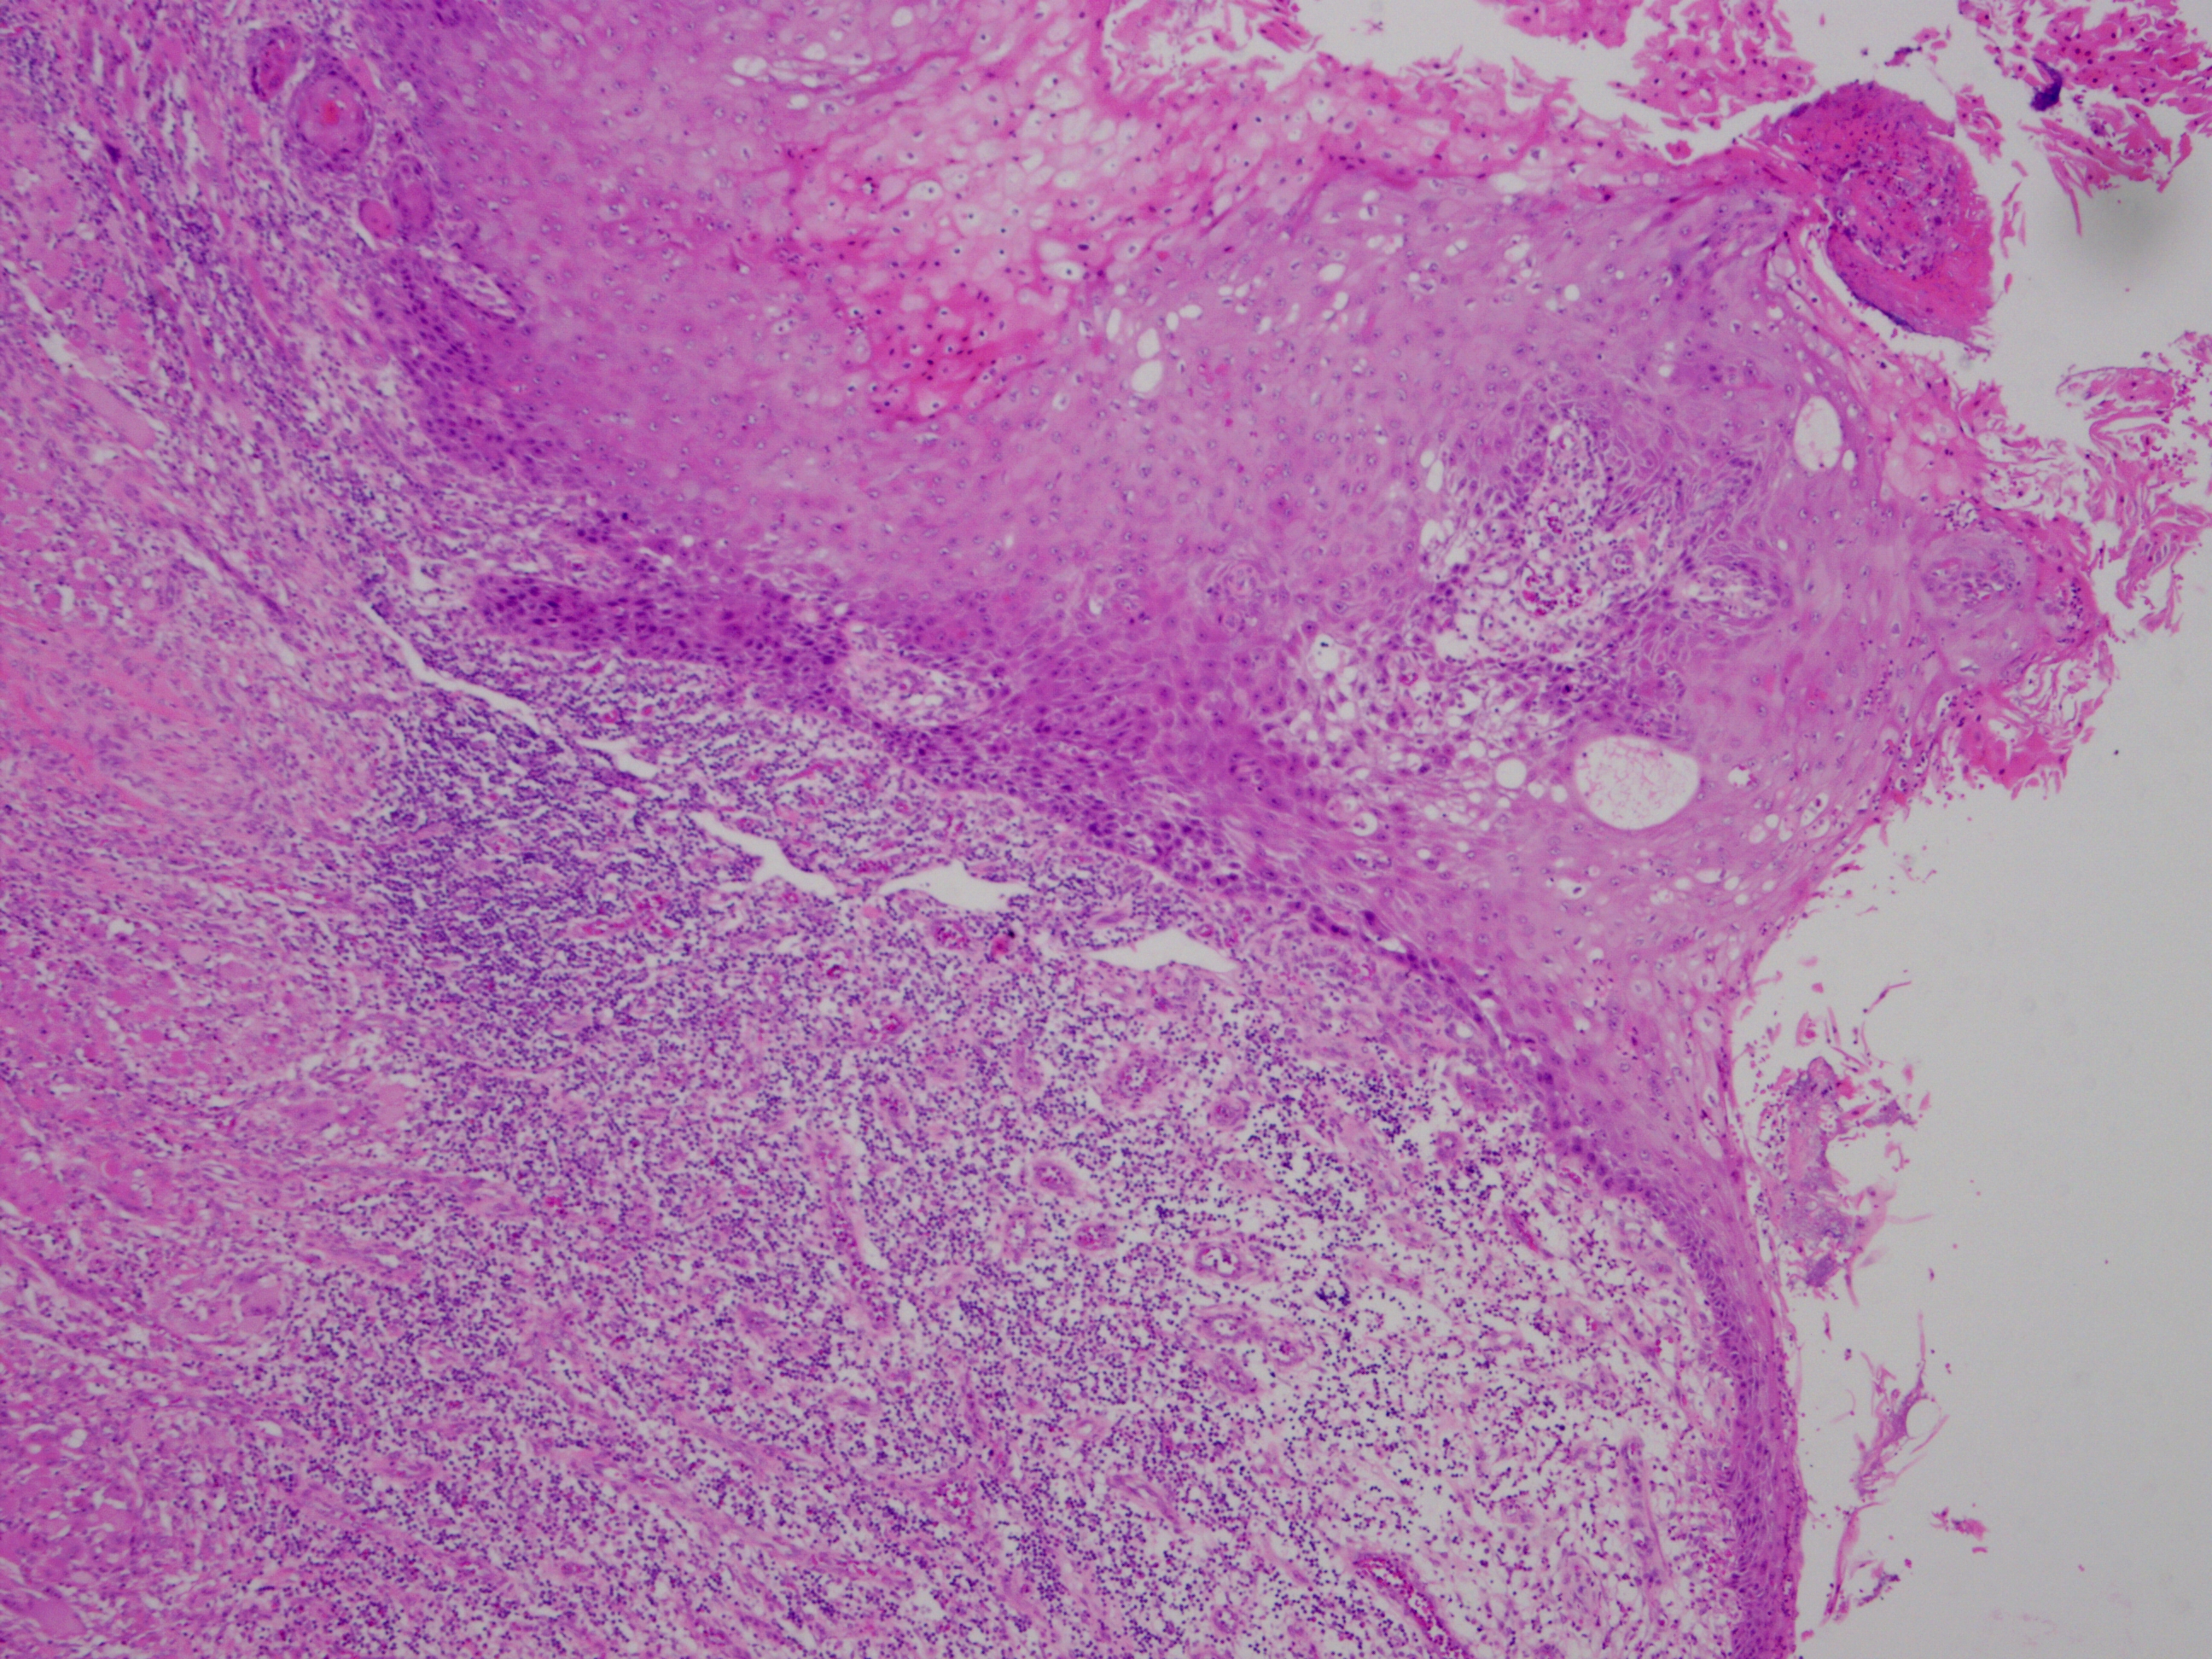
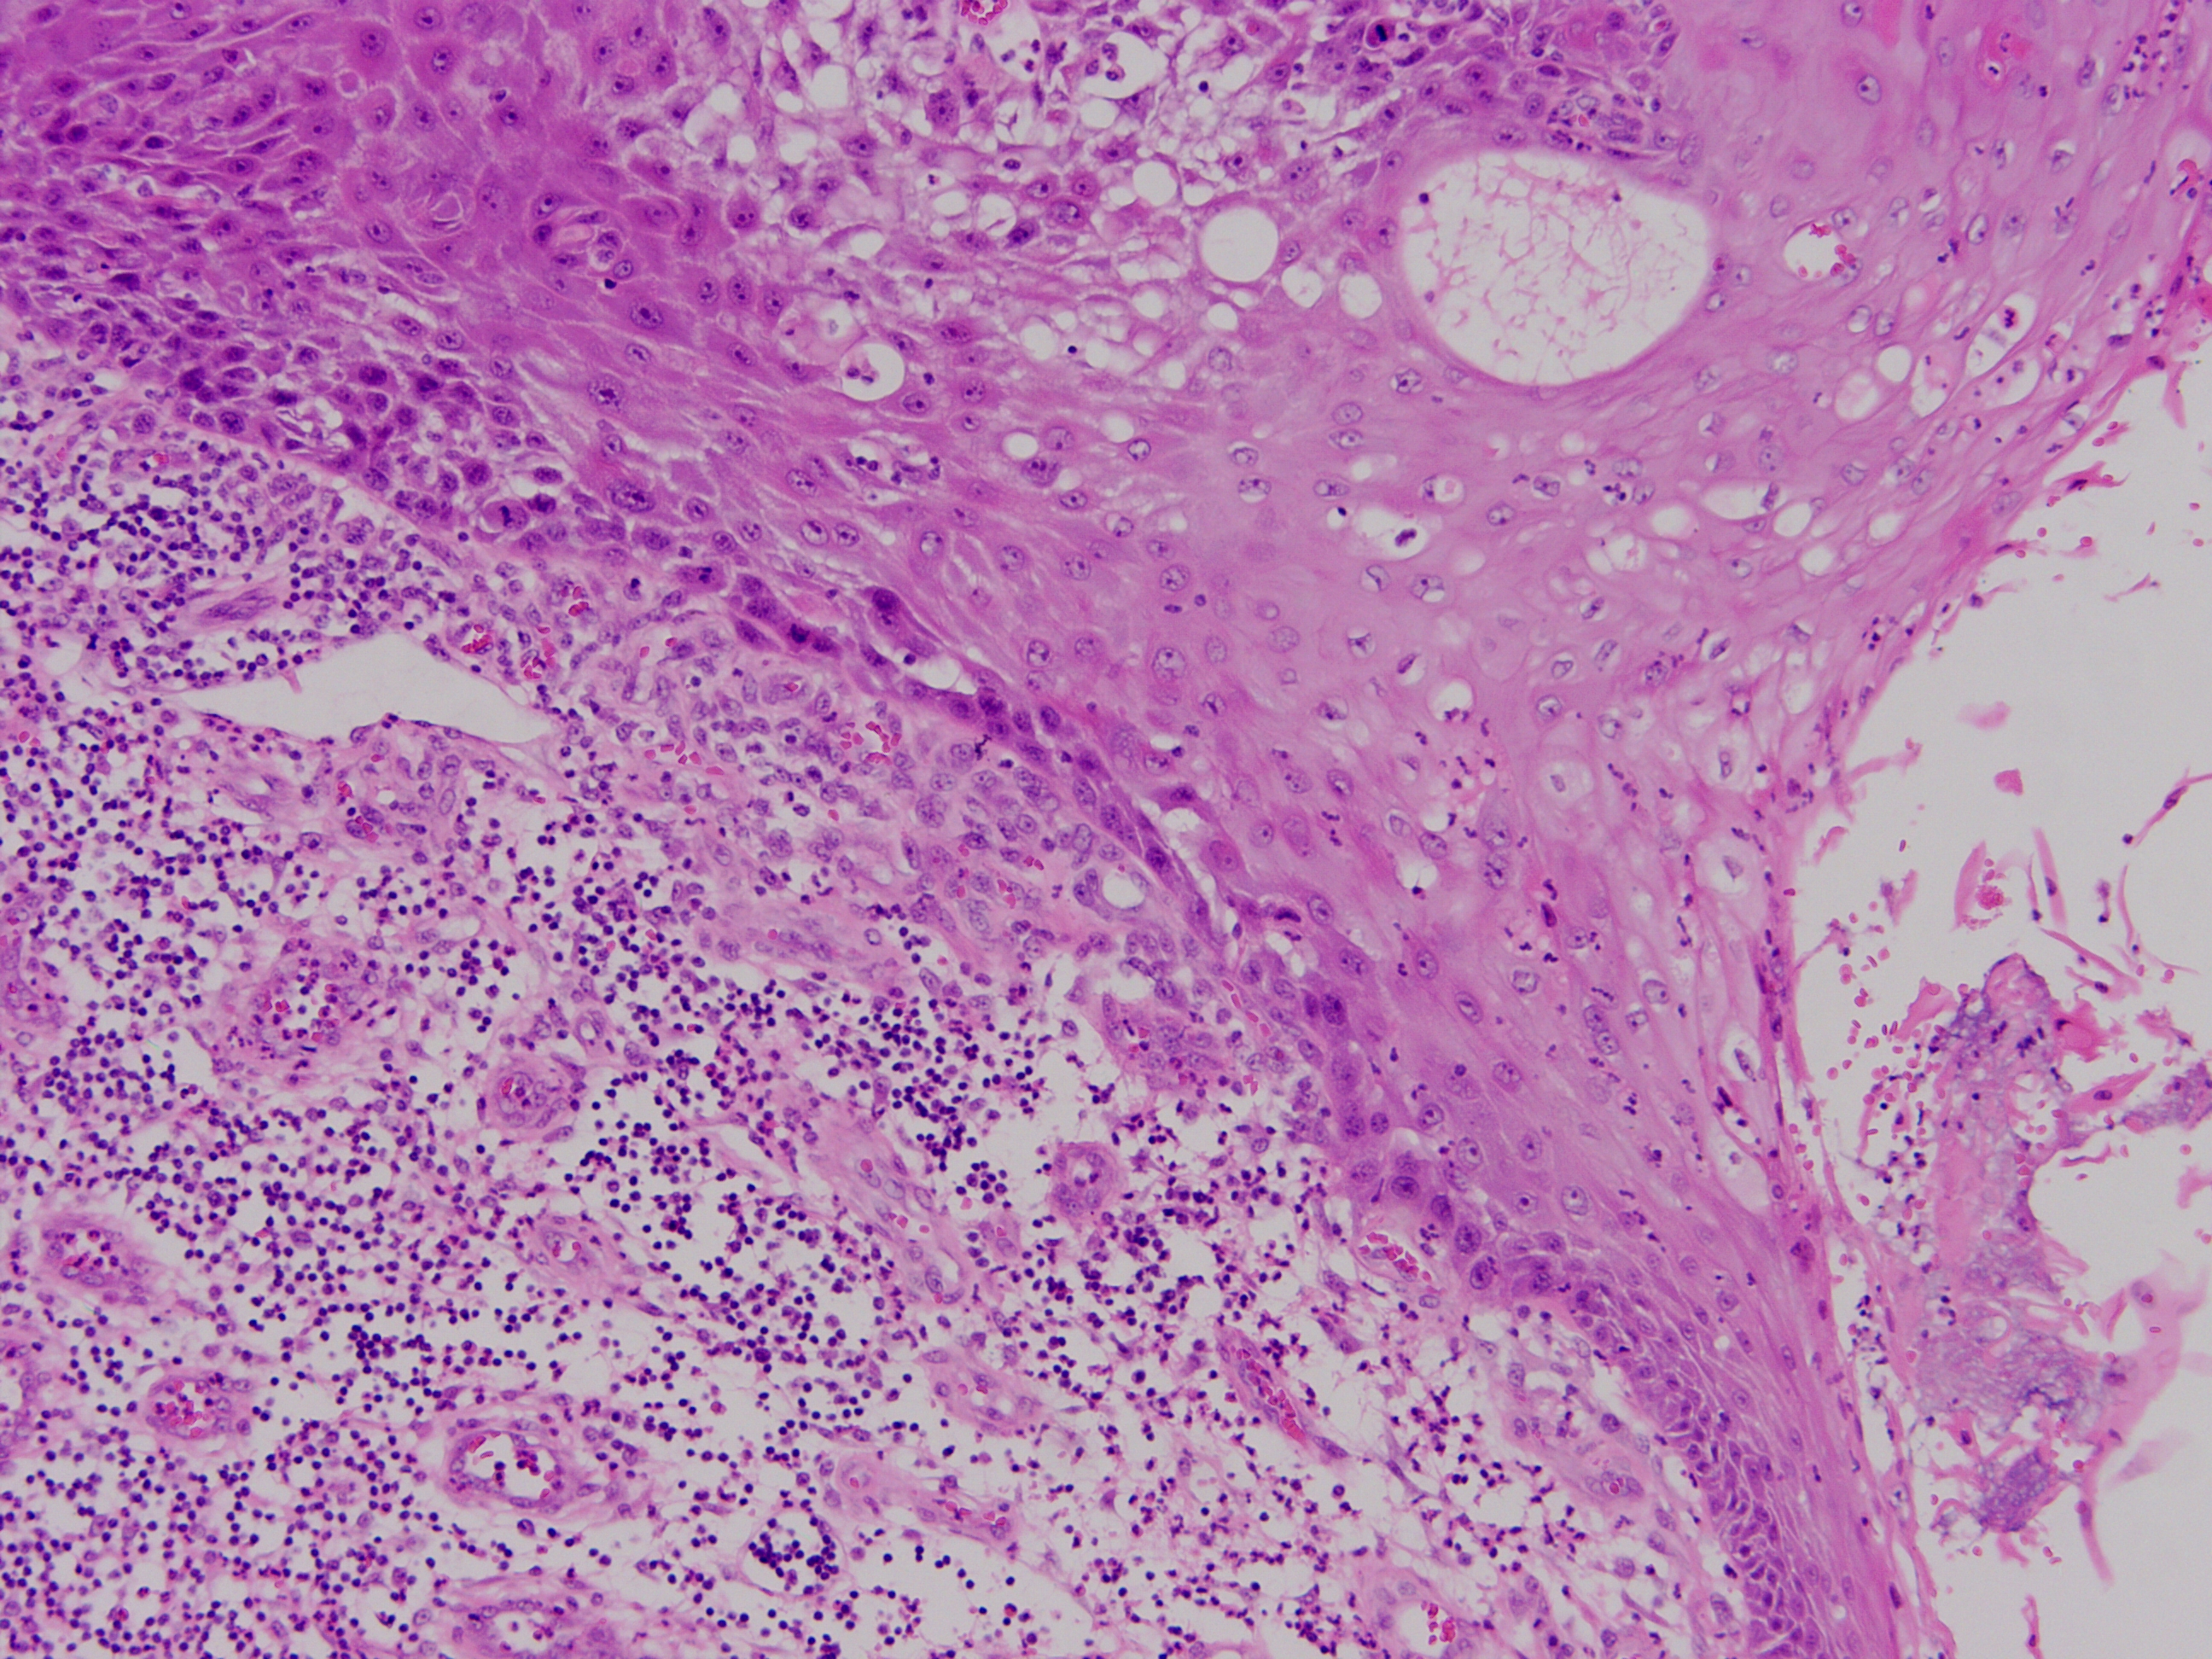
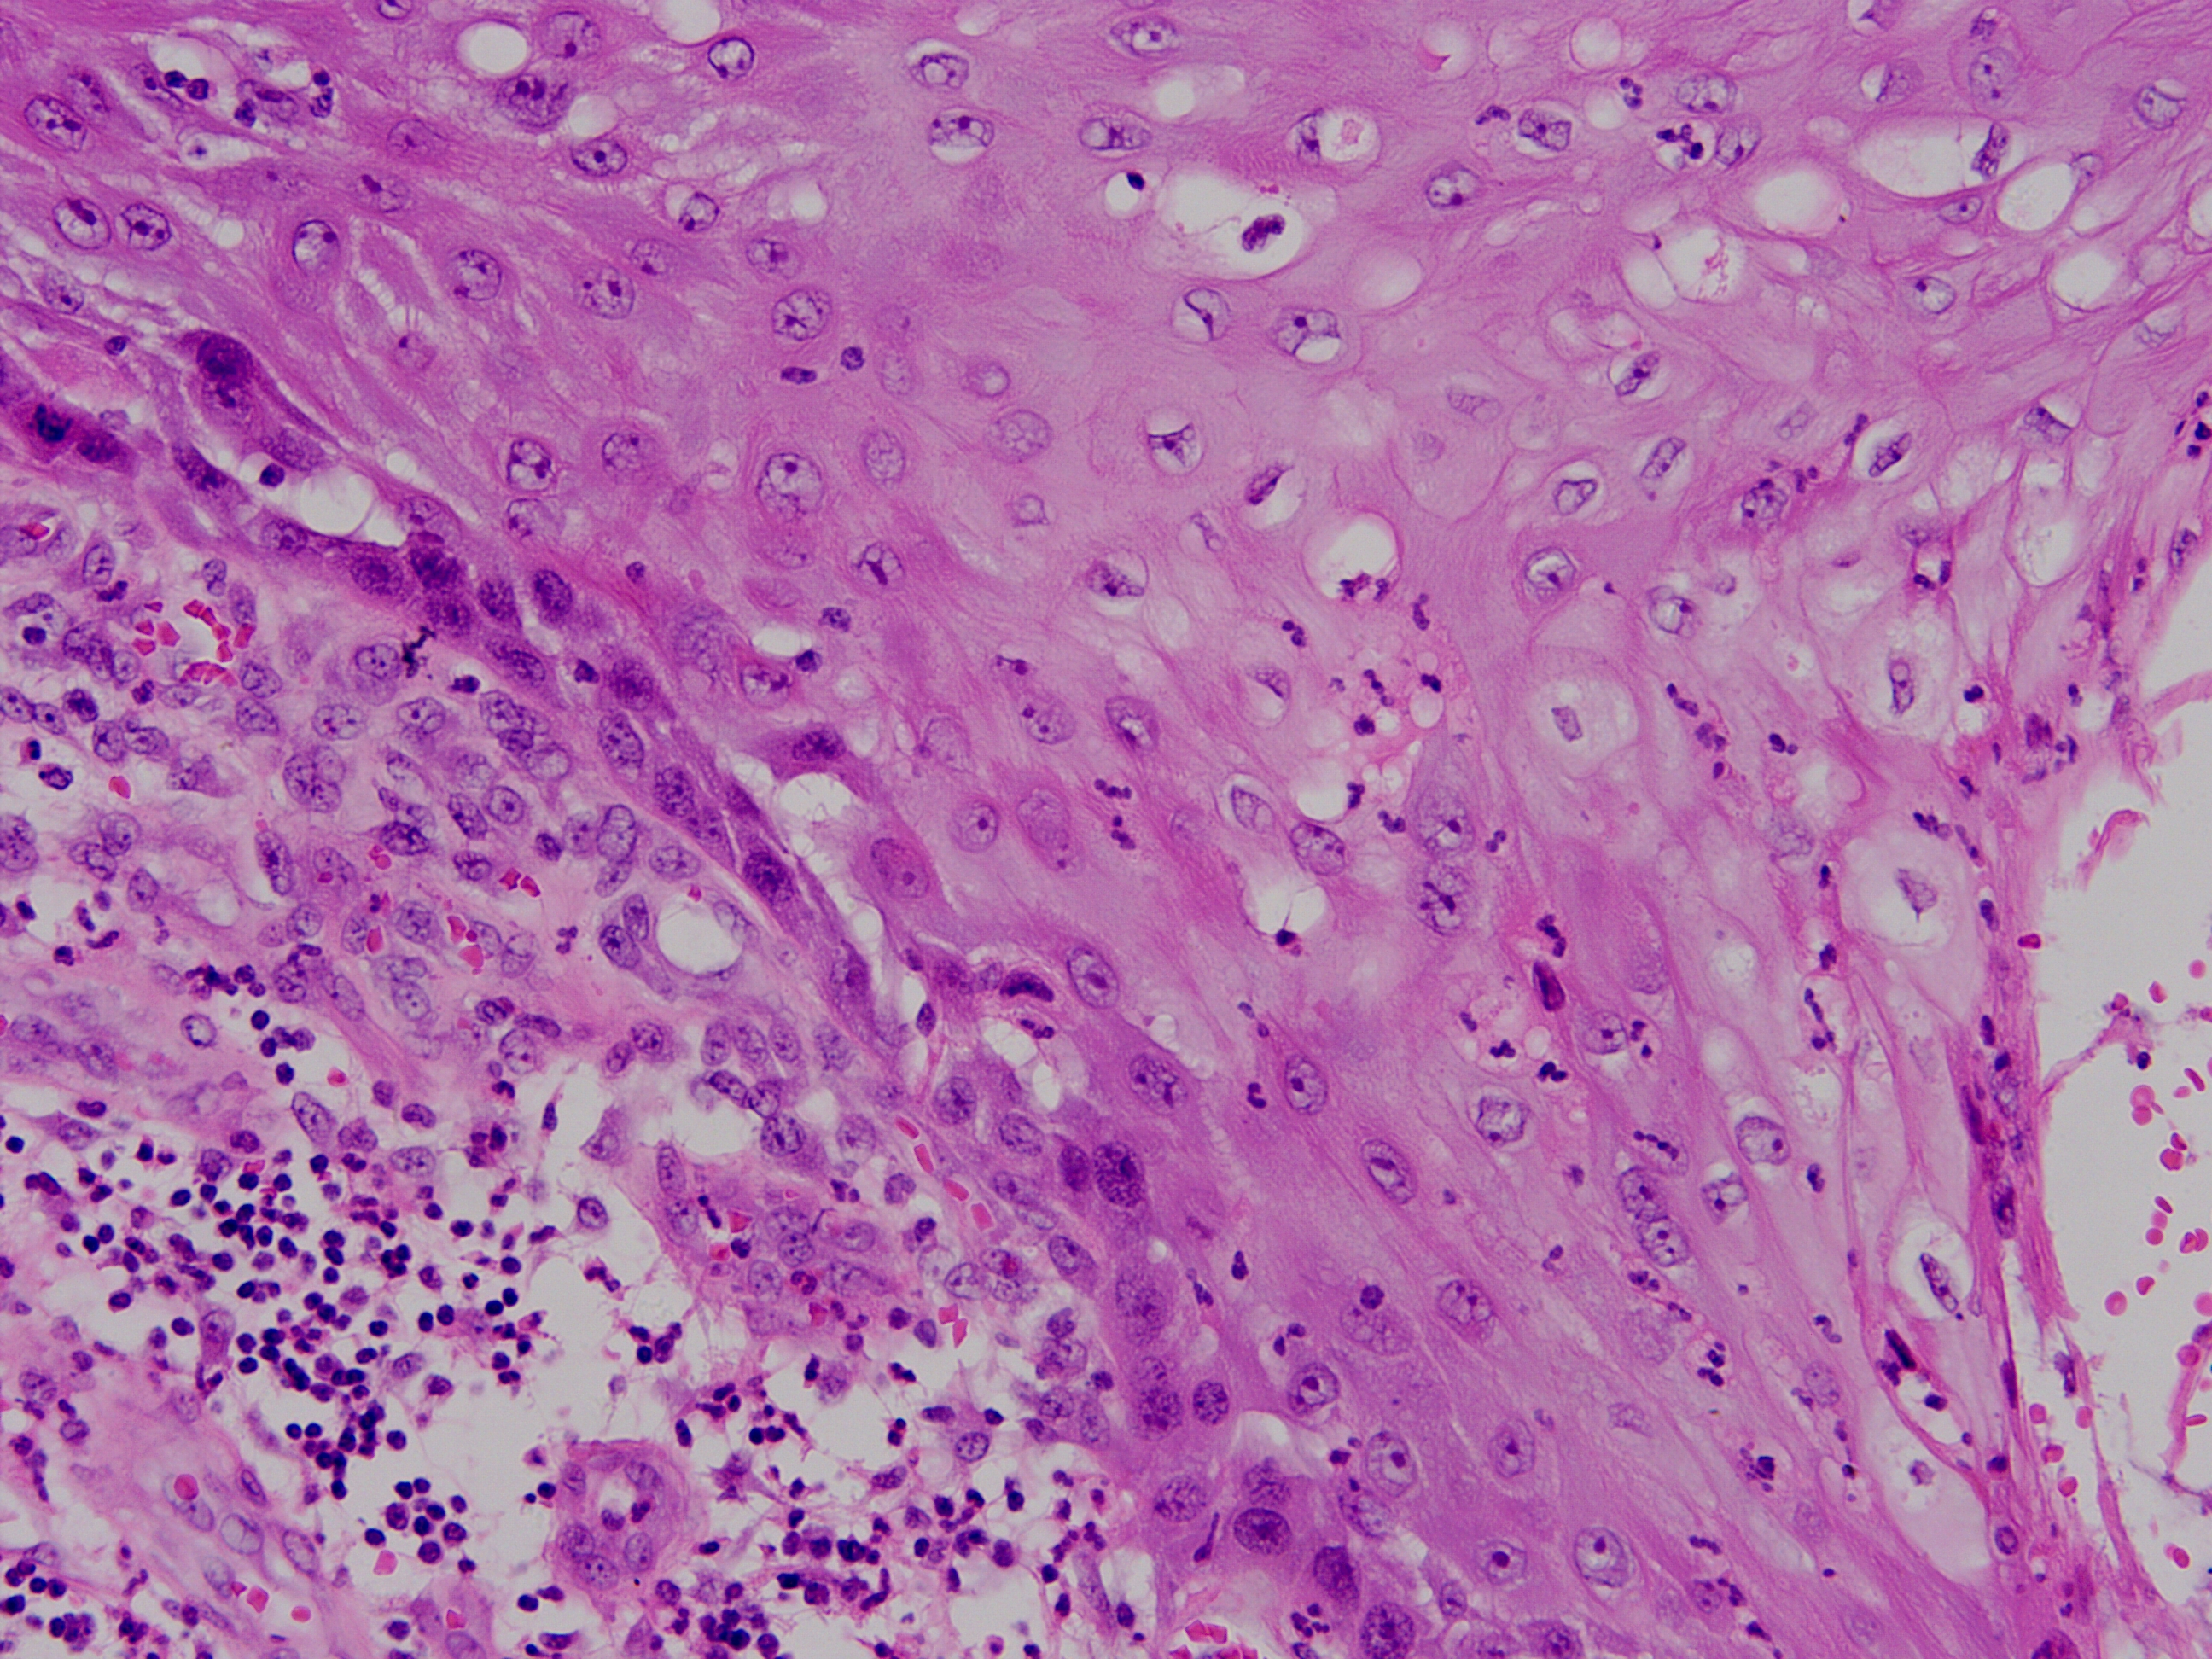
H&E-stained tissue from a patient who had surgery for a lesion of the tongue. The photos show the tumor at original magnifications of x40, x100 and x200, in that order.
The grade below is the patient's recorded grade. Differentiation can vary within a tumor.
Diagnosis: oral squamous cell carcinoma
Tumor differentiation: well differentiated